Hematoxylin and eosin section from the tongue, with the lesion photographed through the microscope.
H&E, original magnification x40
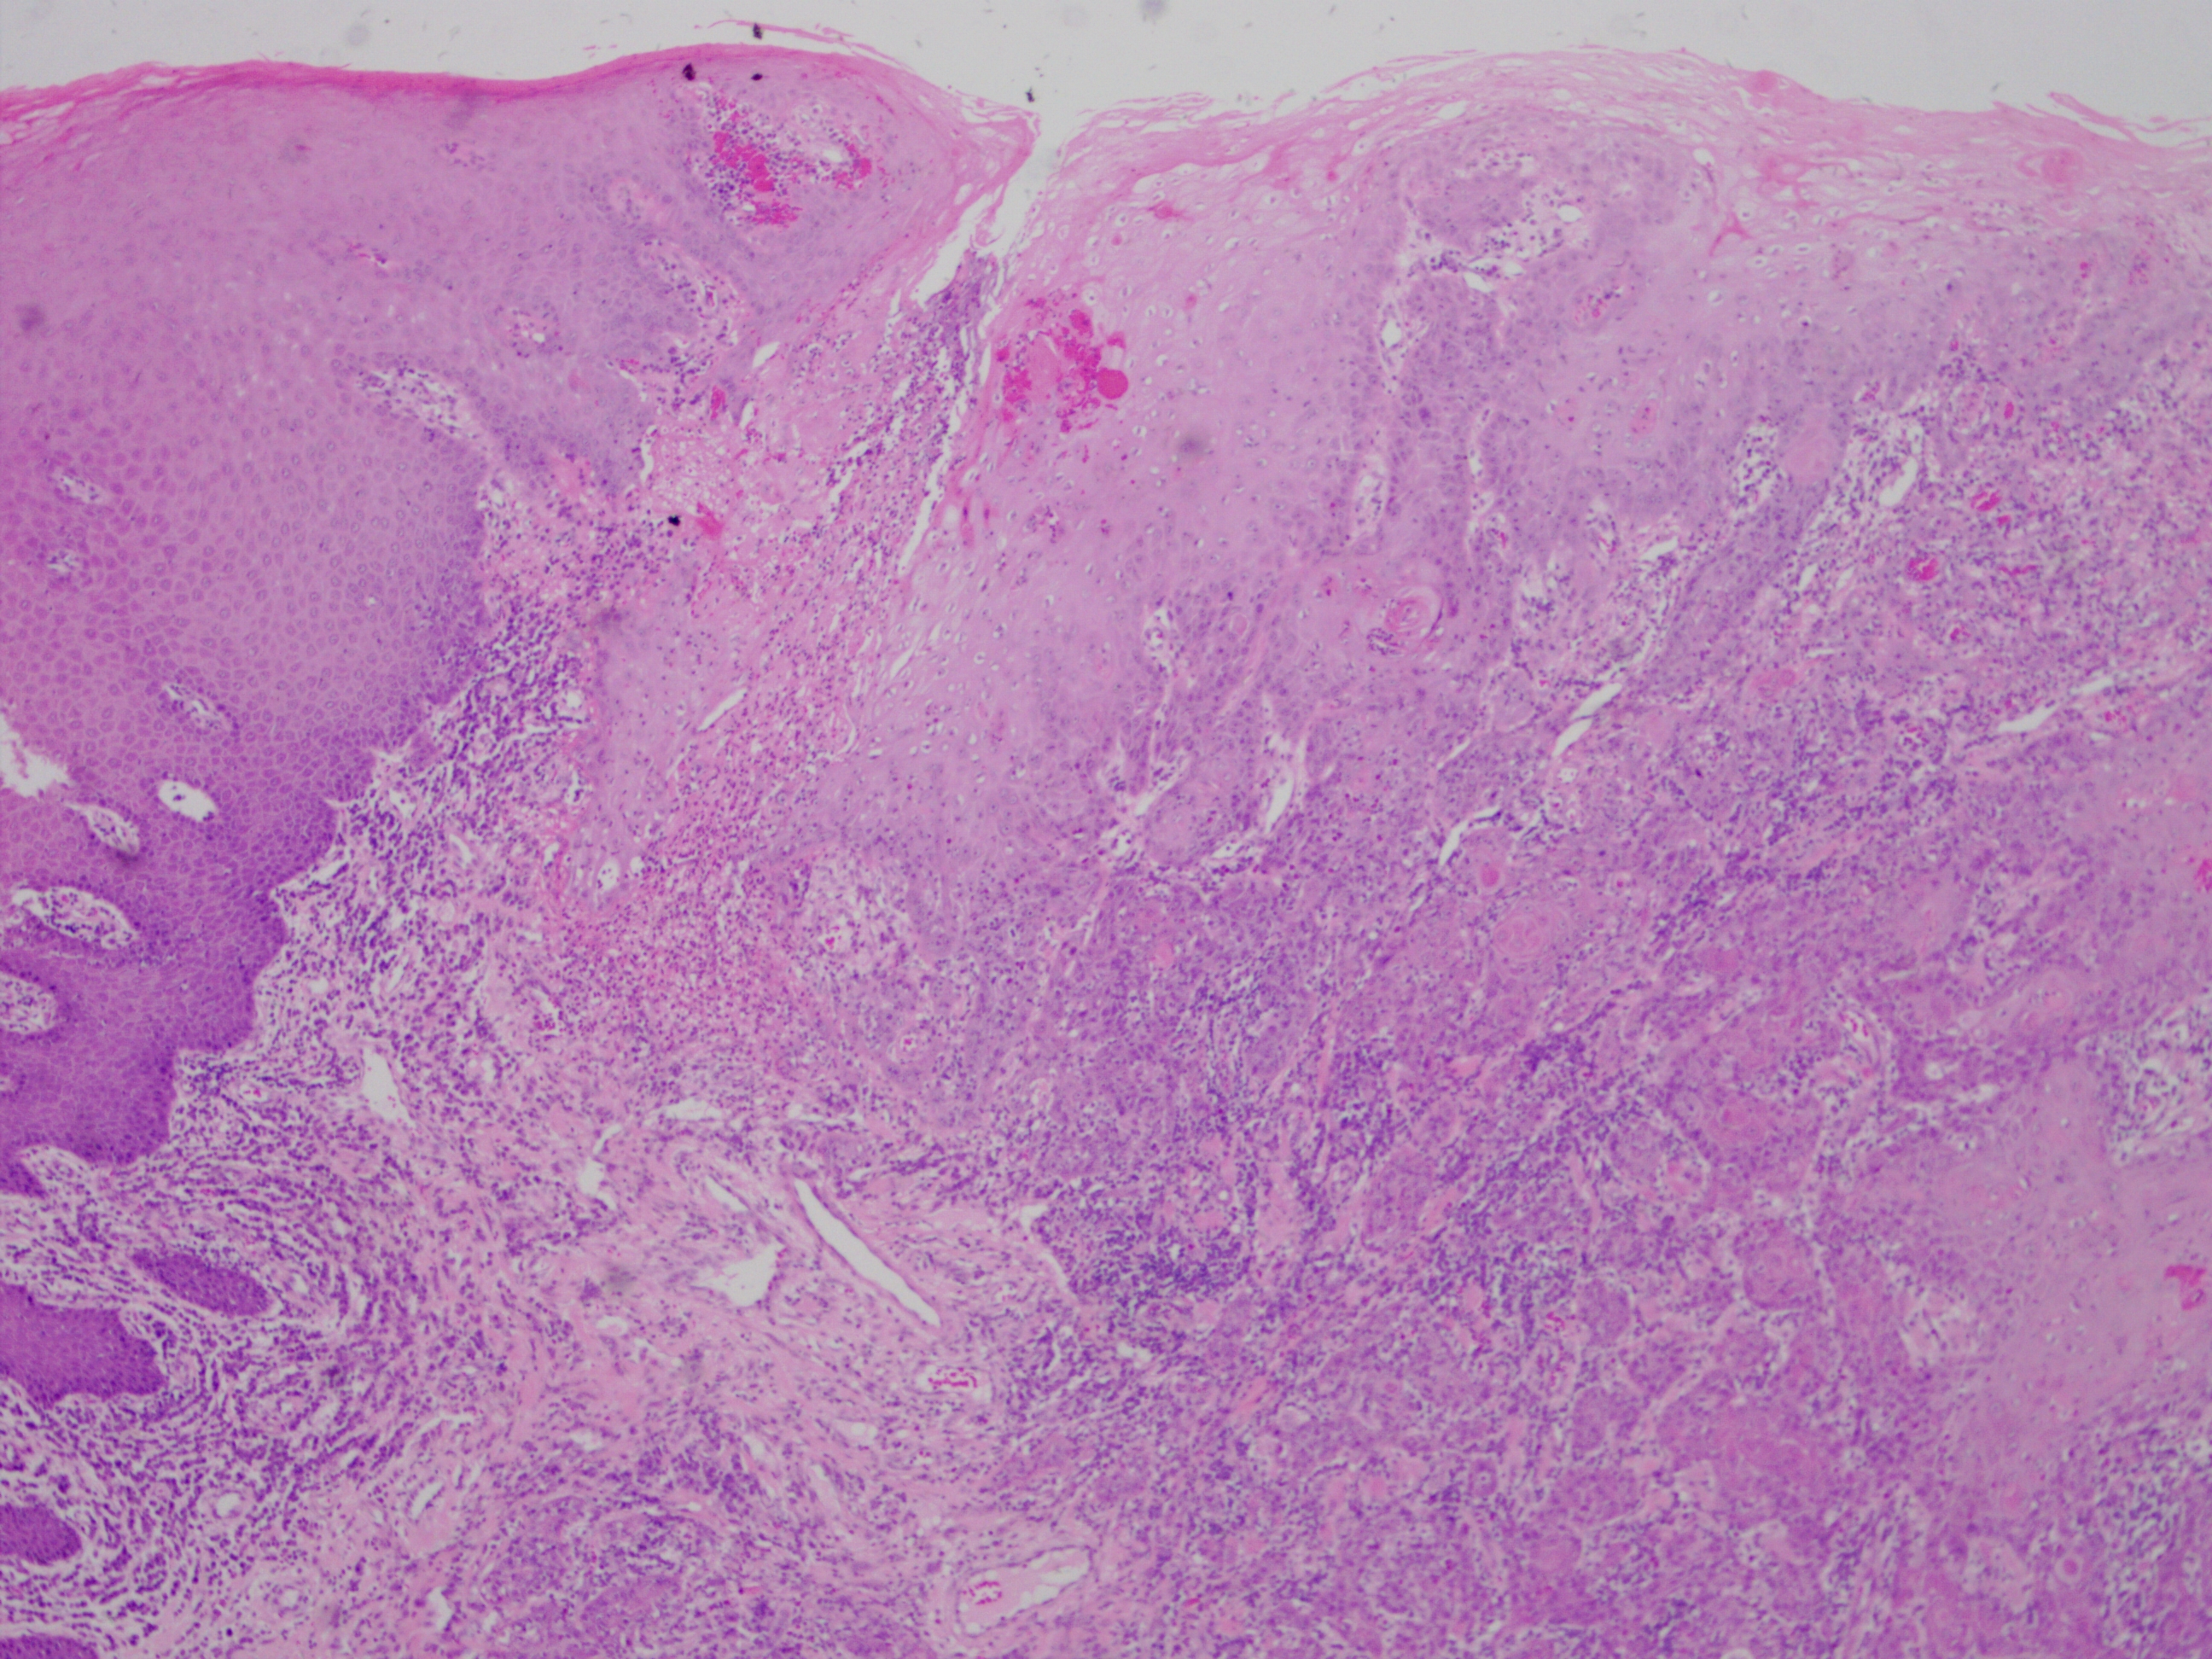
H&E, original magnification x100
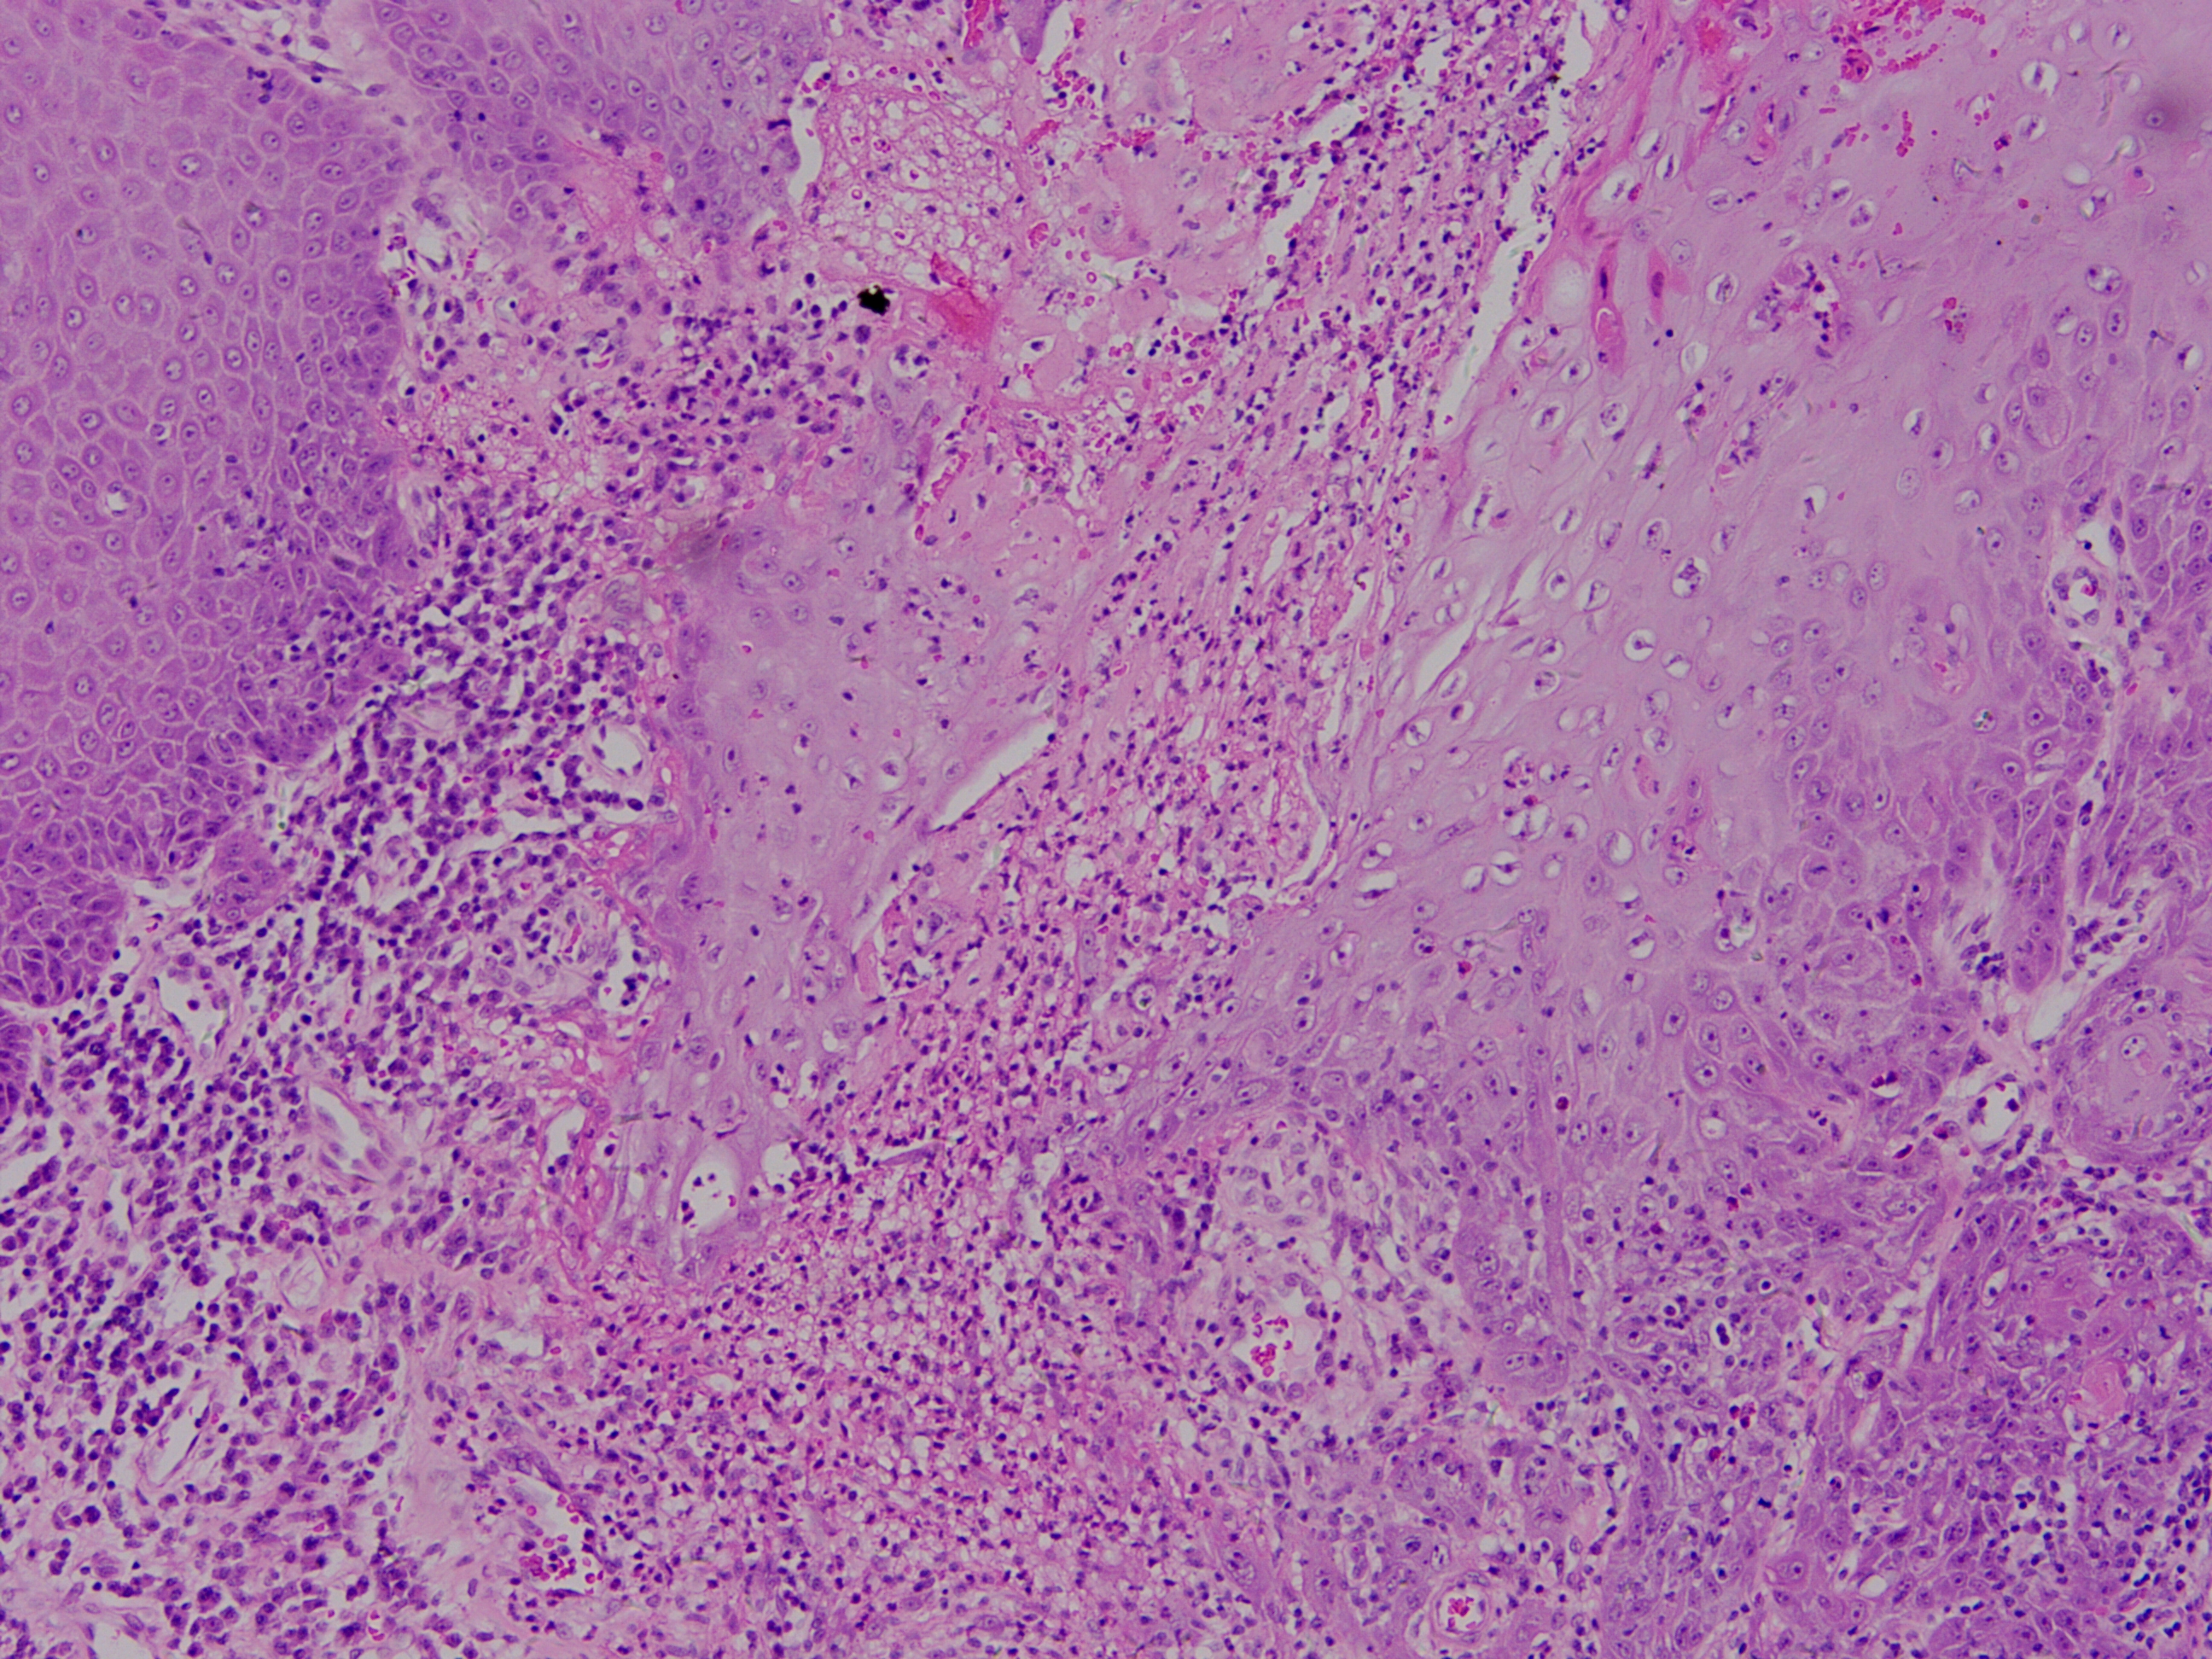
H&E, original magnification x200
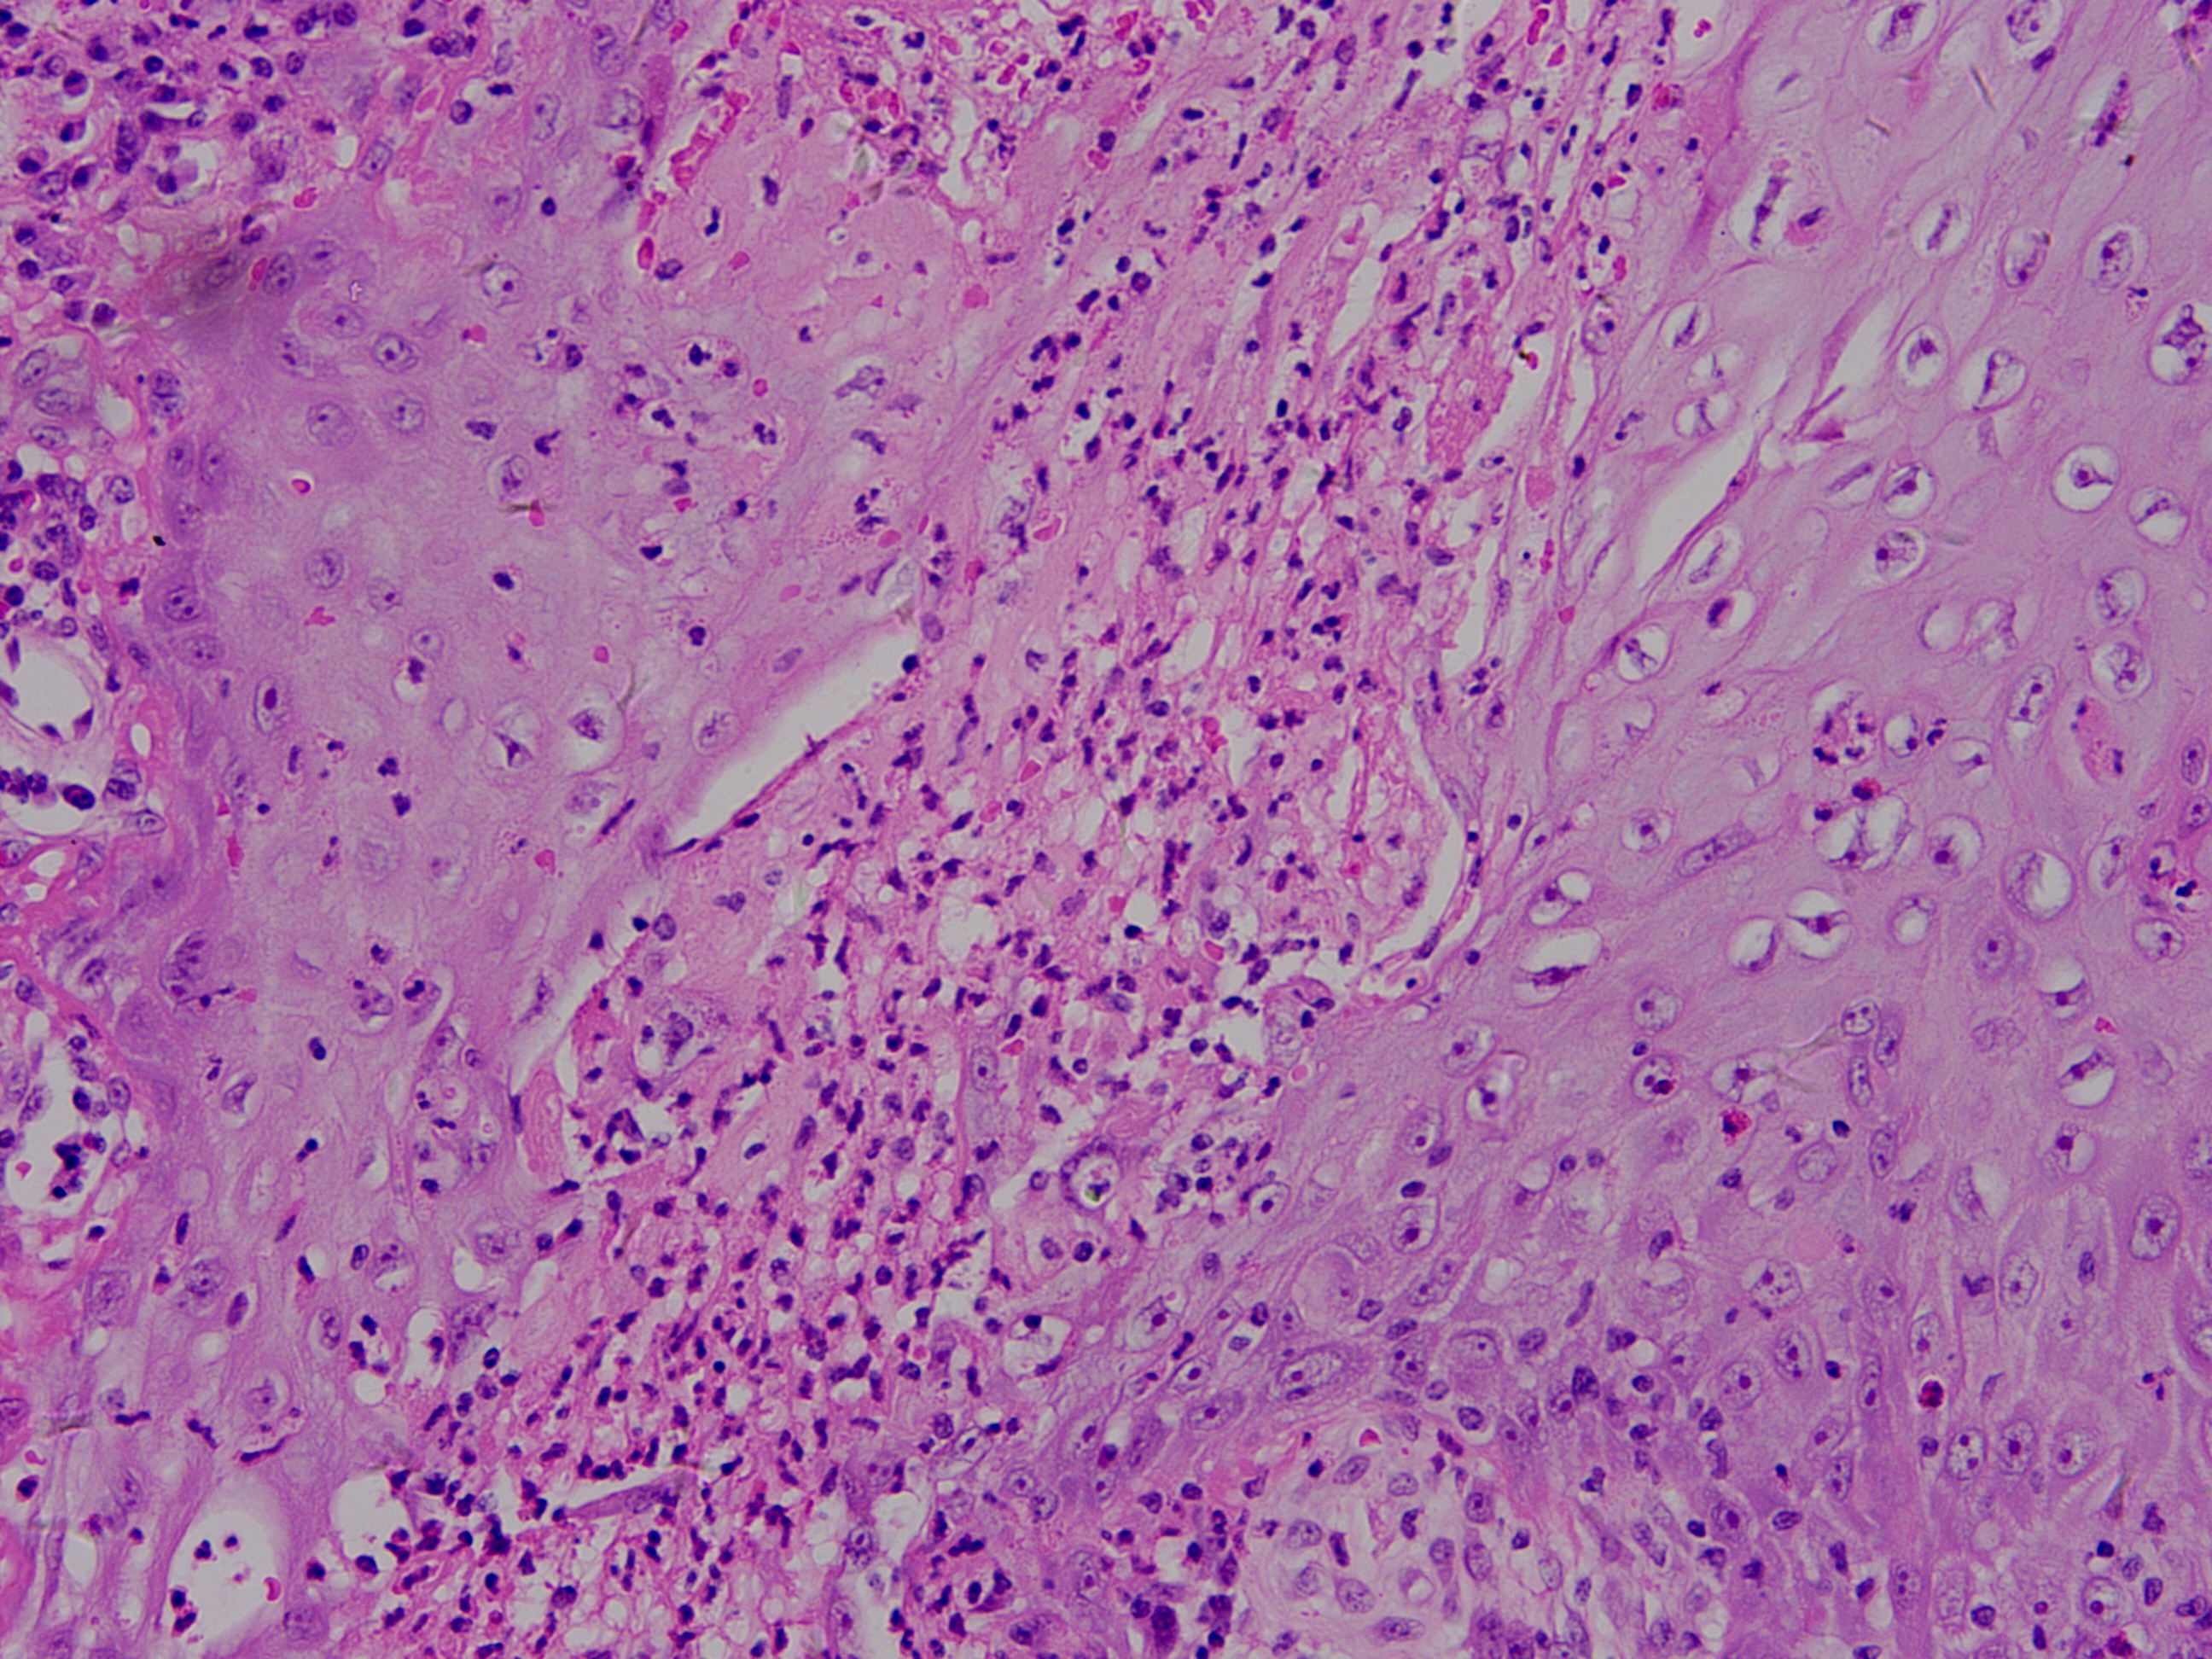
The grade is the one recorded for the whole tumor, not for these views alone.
Diagnosis: squamous cell carcinoma
Histologic grade: well differentiated